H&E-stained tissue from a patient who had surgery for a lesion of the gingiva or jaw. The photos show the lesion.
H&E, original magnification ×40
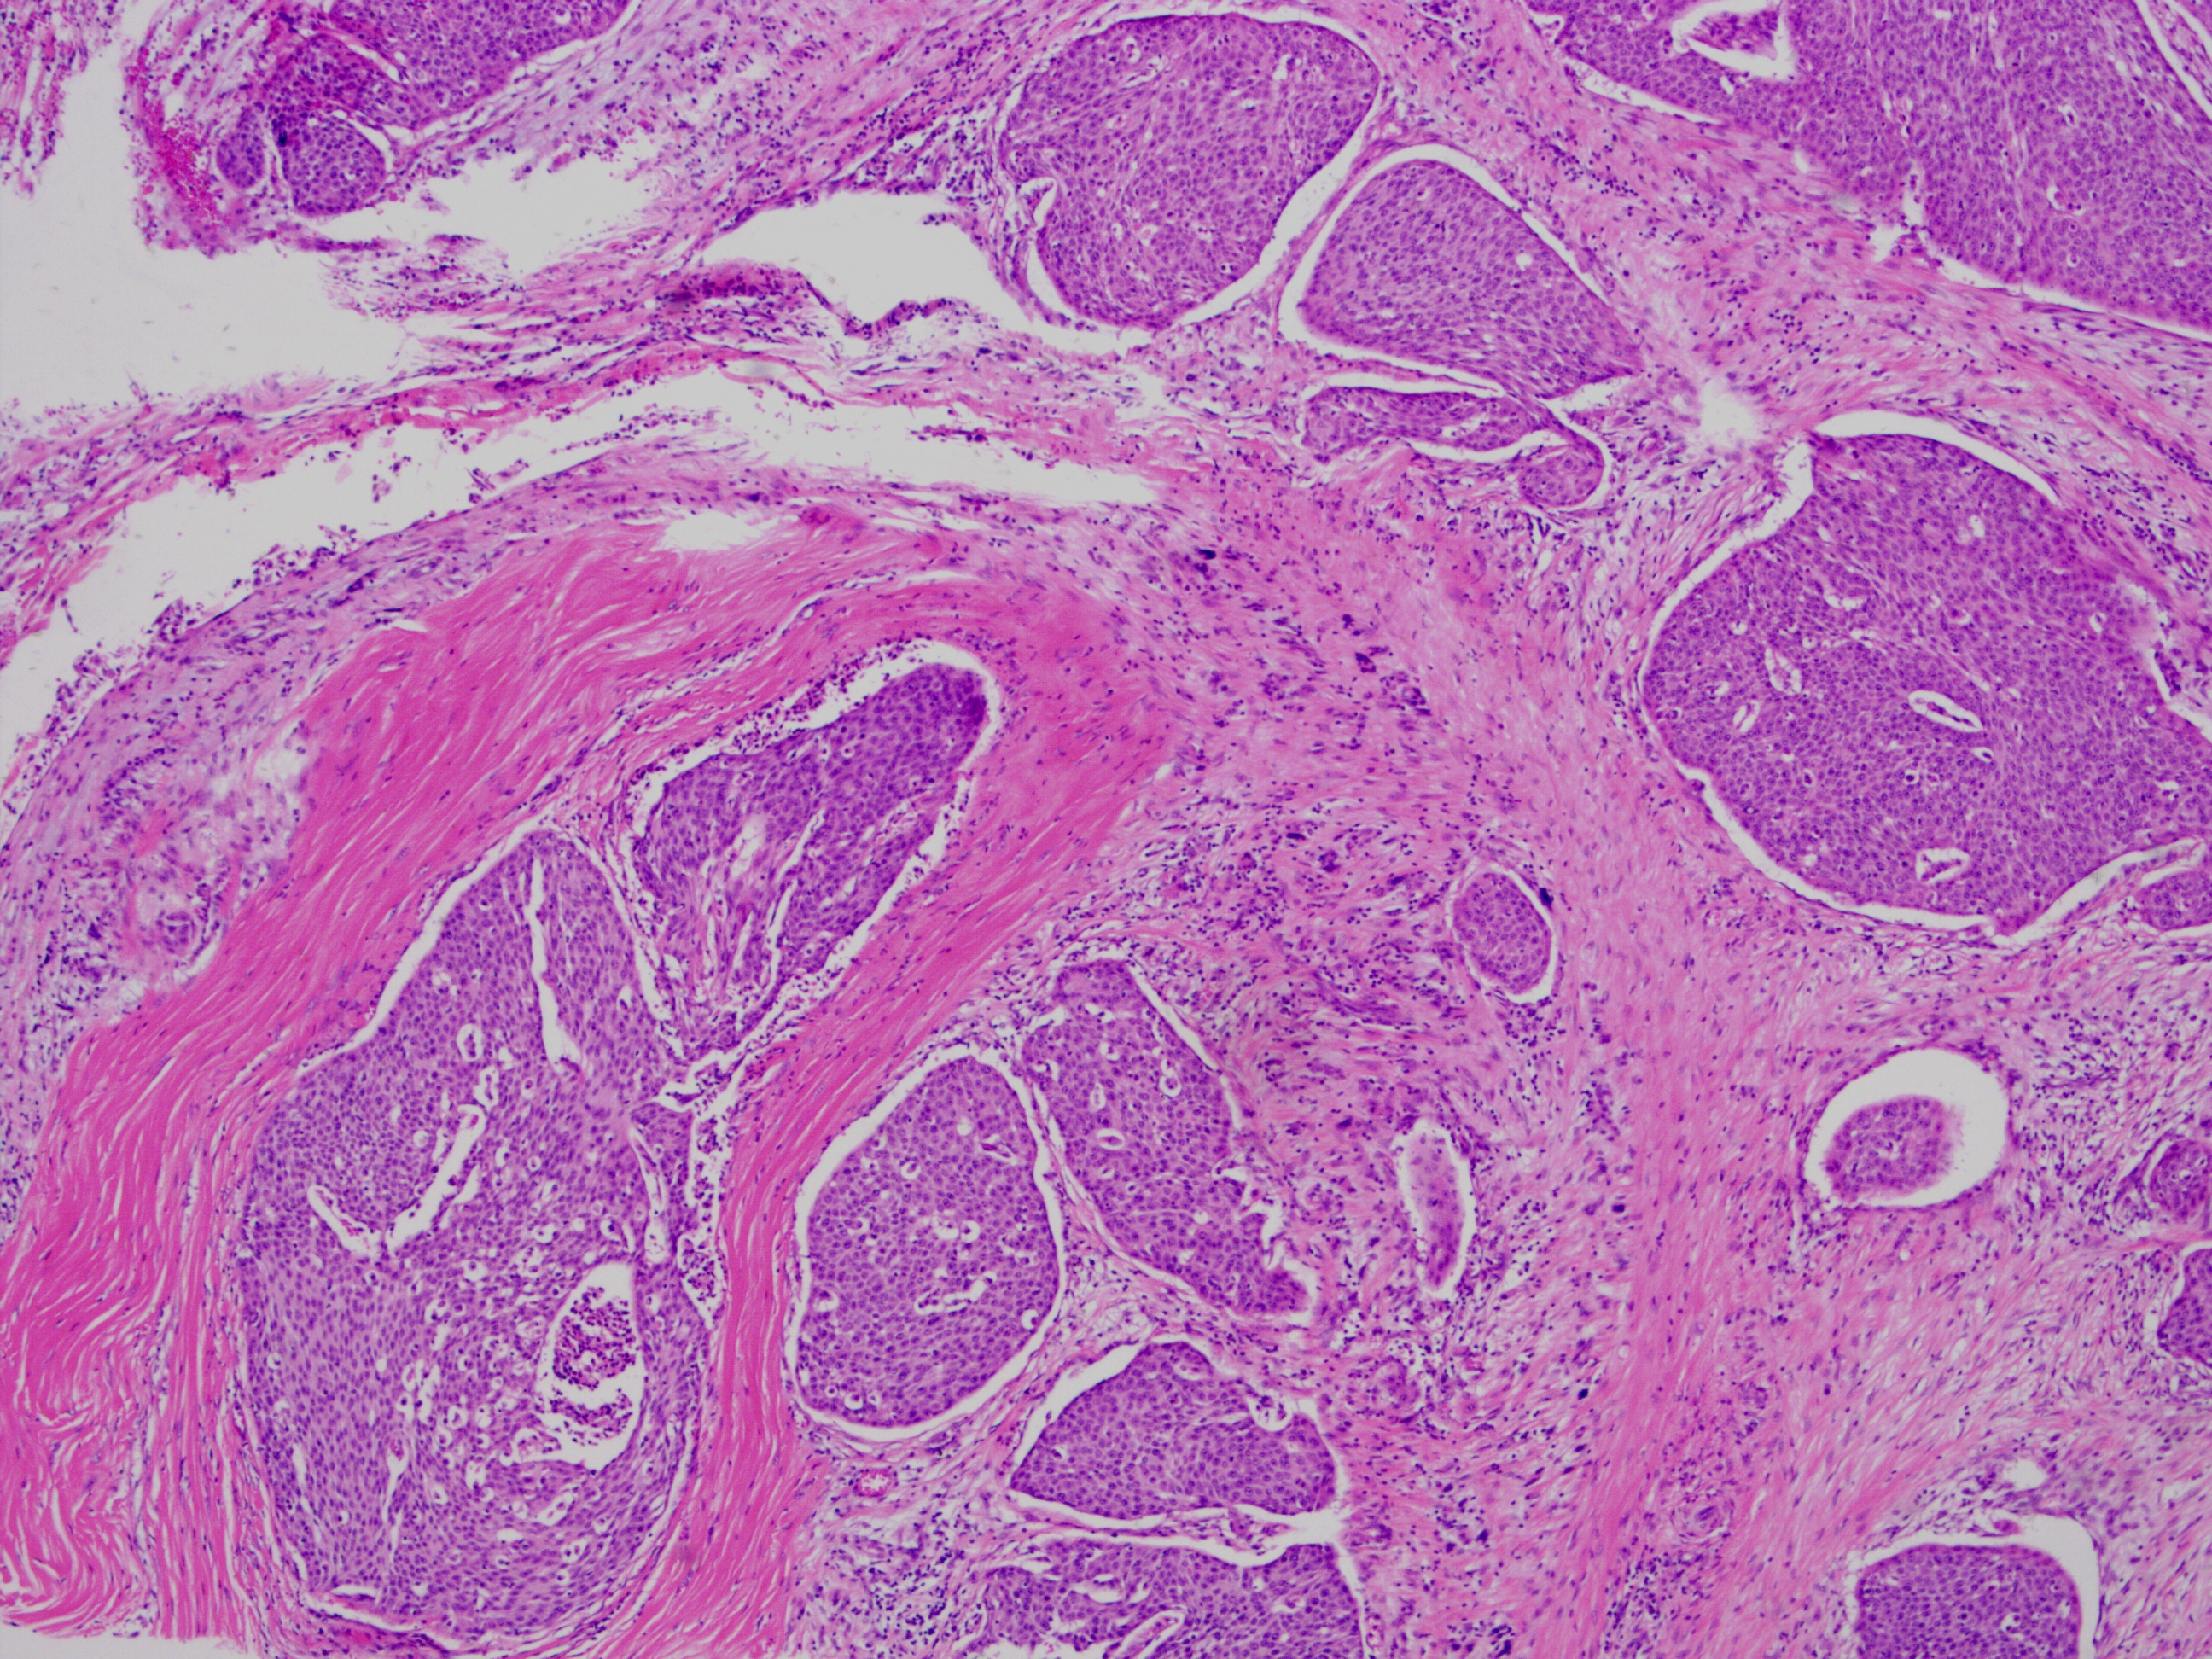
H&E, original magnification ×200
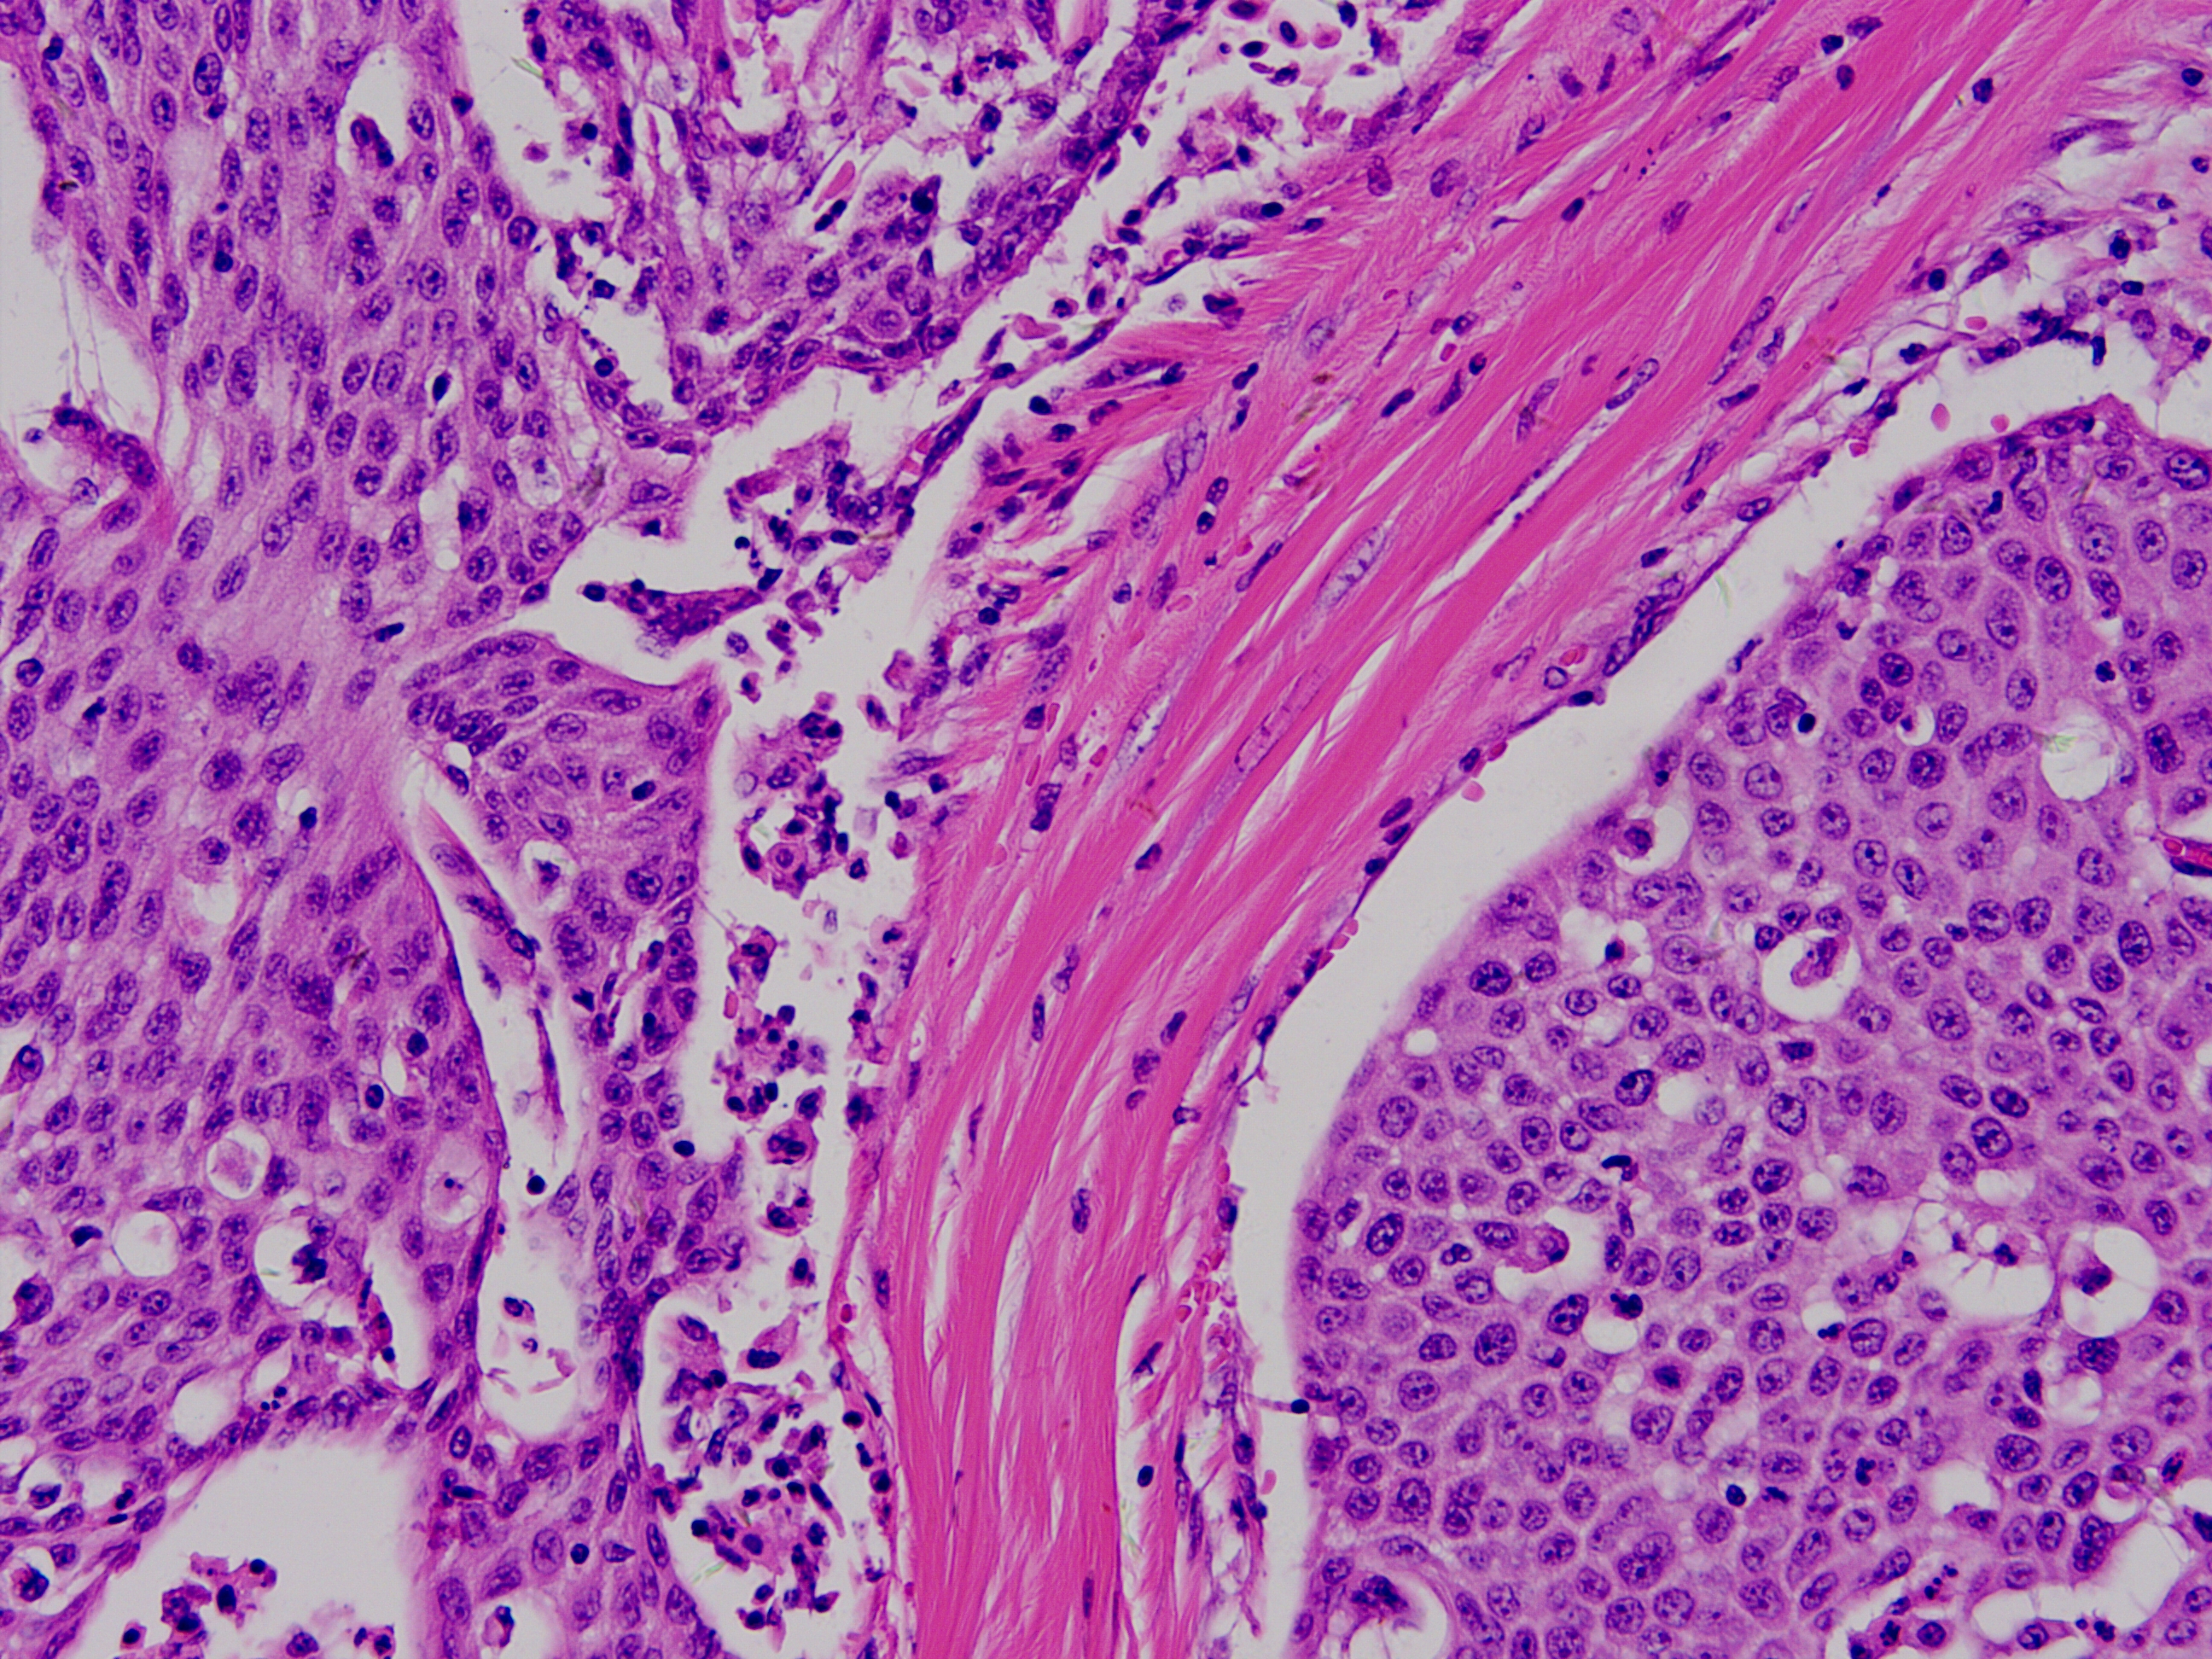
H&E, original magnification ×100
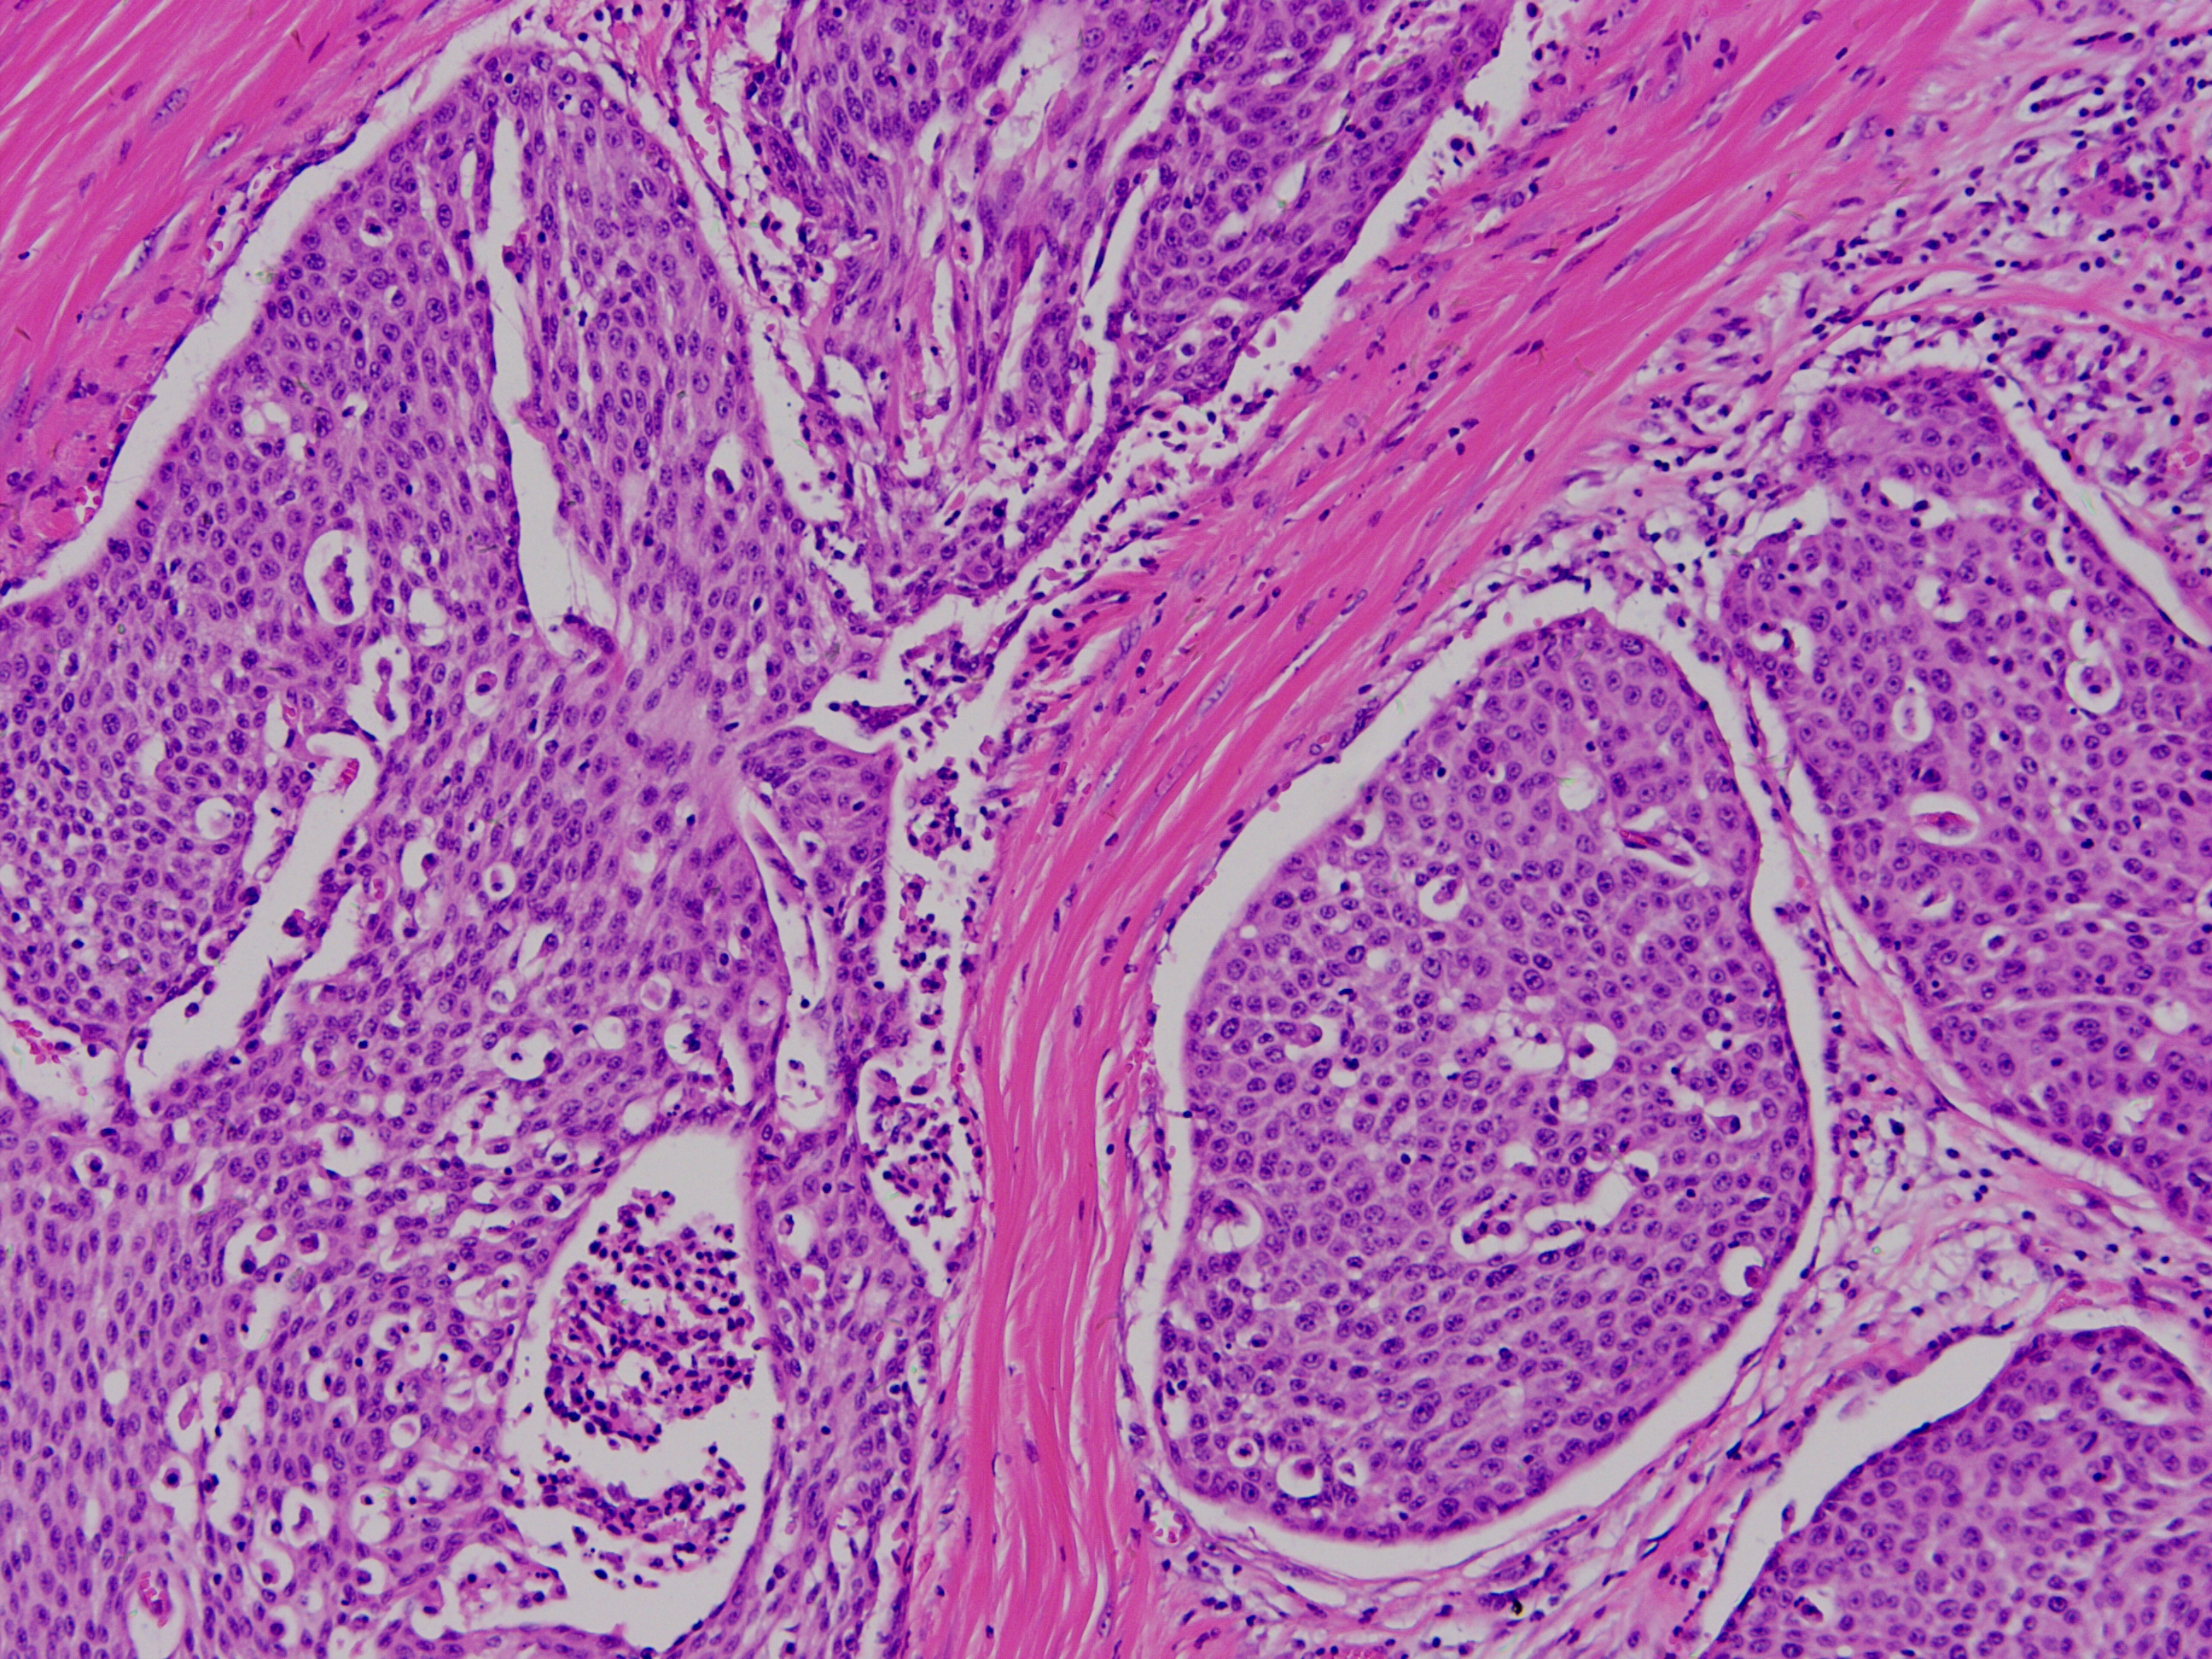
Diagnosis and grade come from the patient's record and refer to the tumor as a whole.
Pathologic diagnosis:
Squamous cell carcinoma, poorly differentiated.